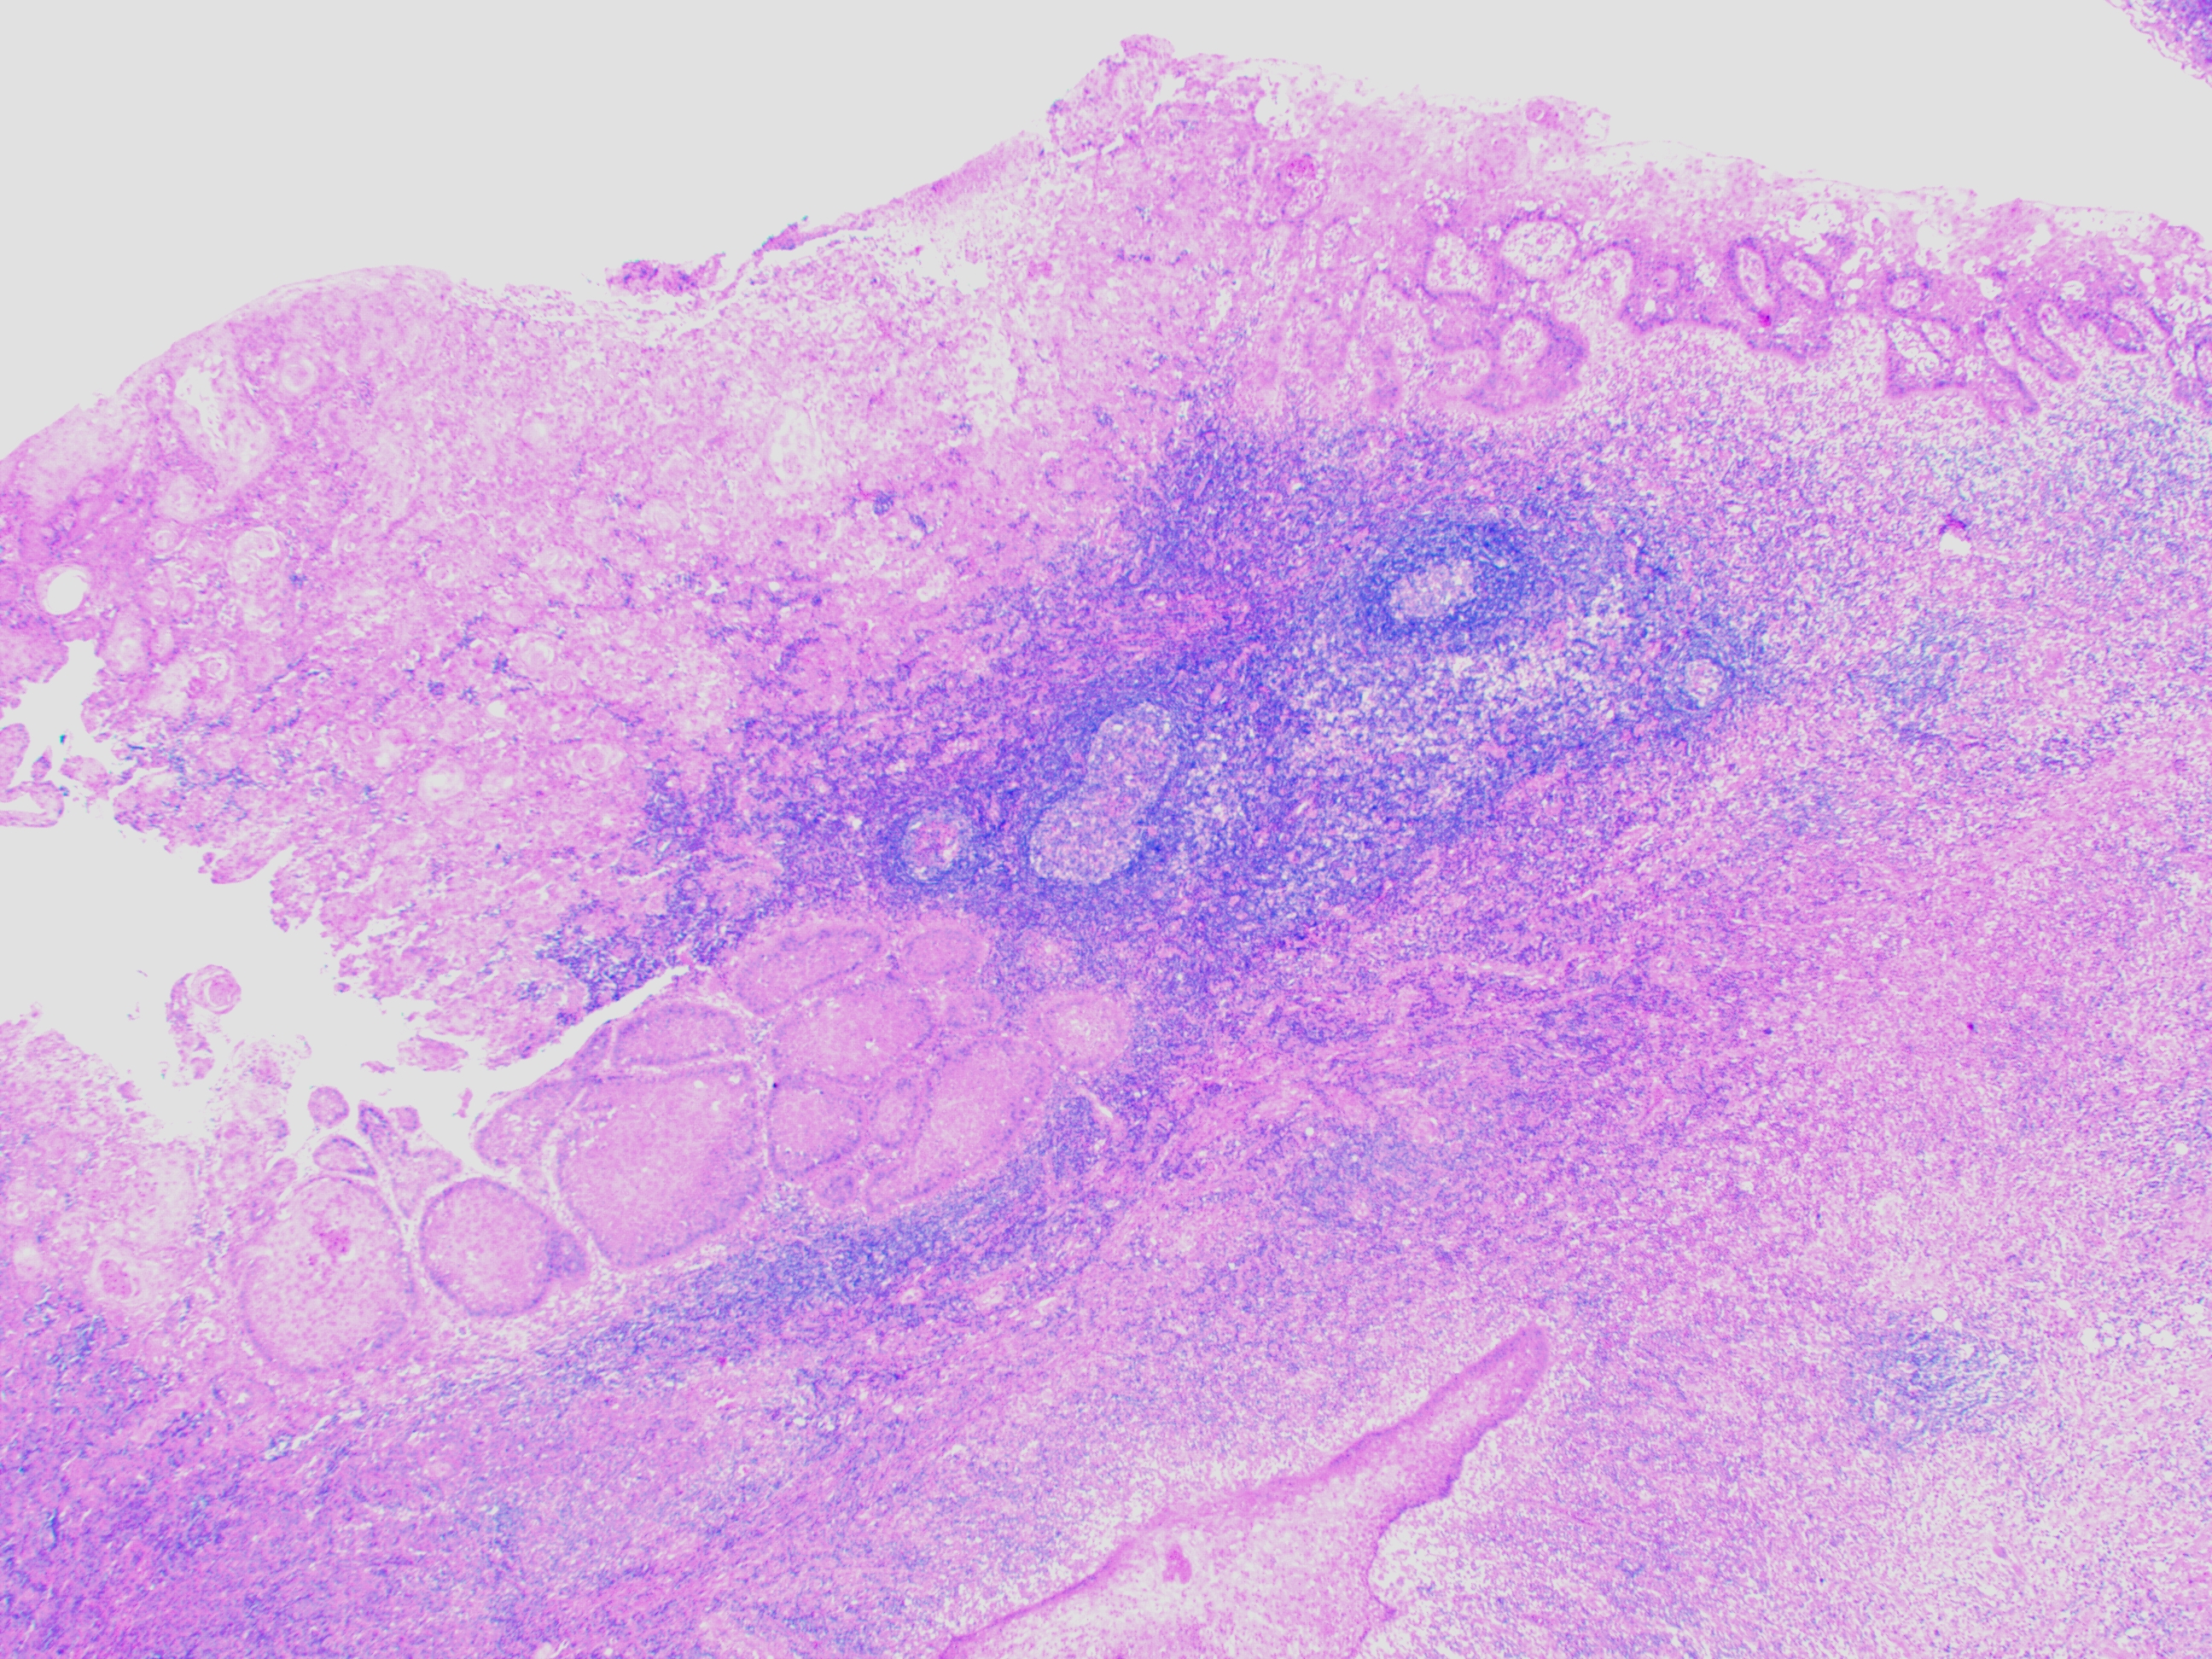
(H&E, original magnification x20)
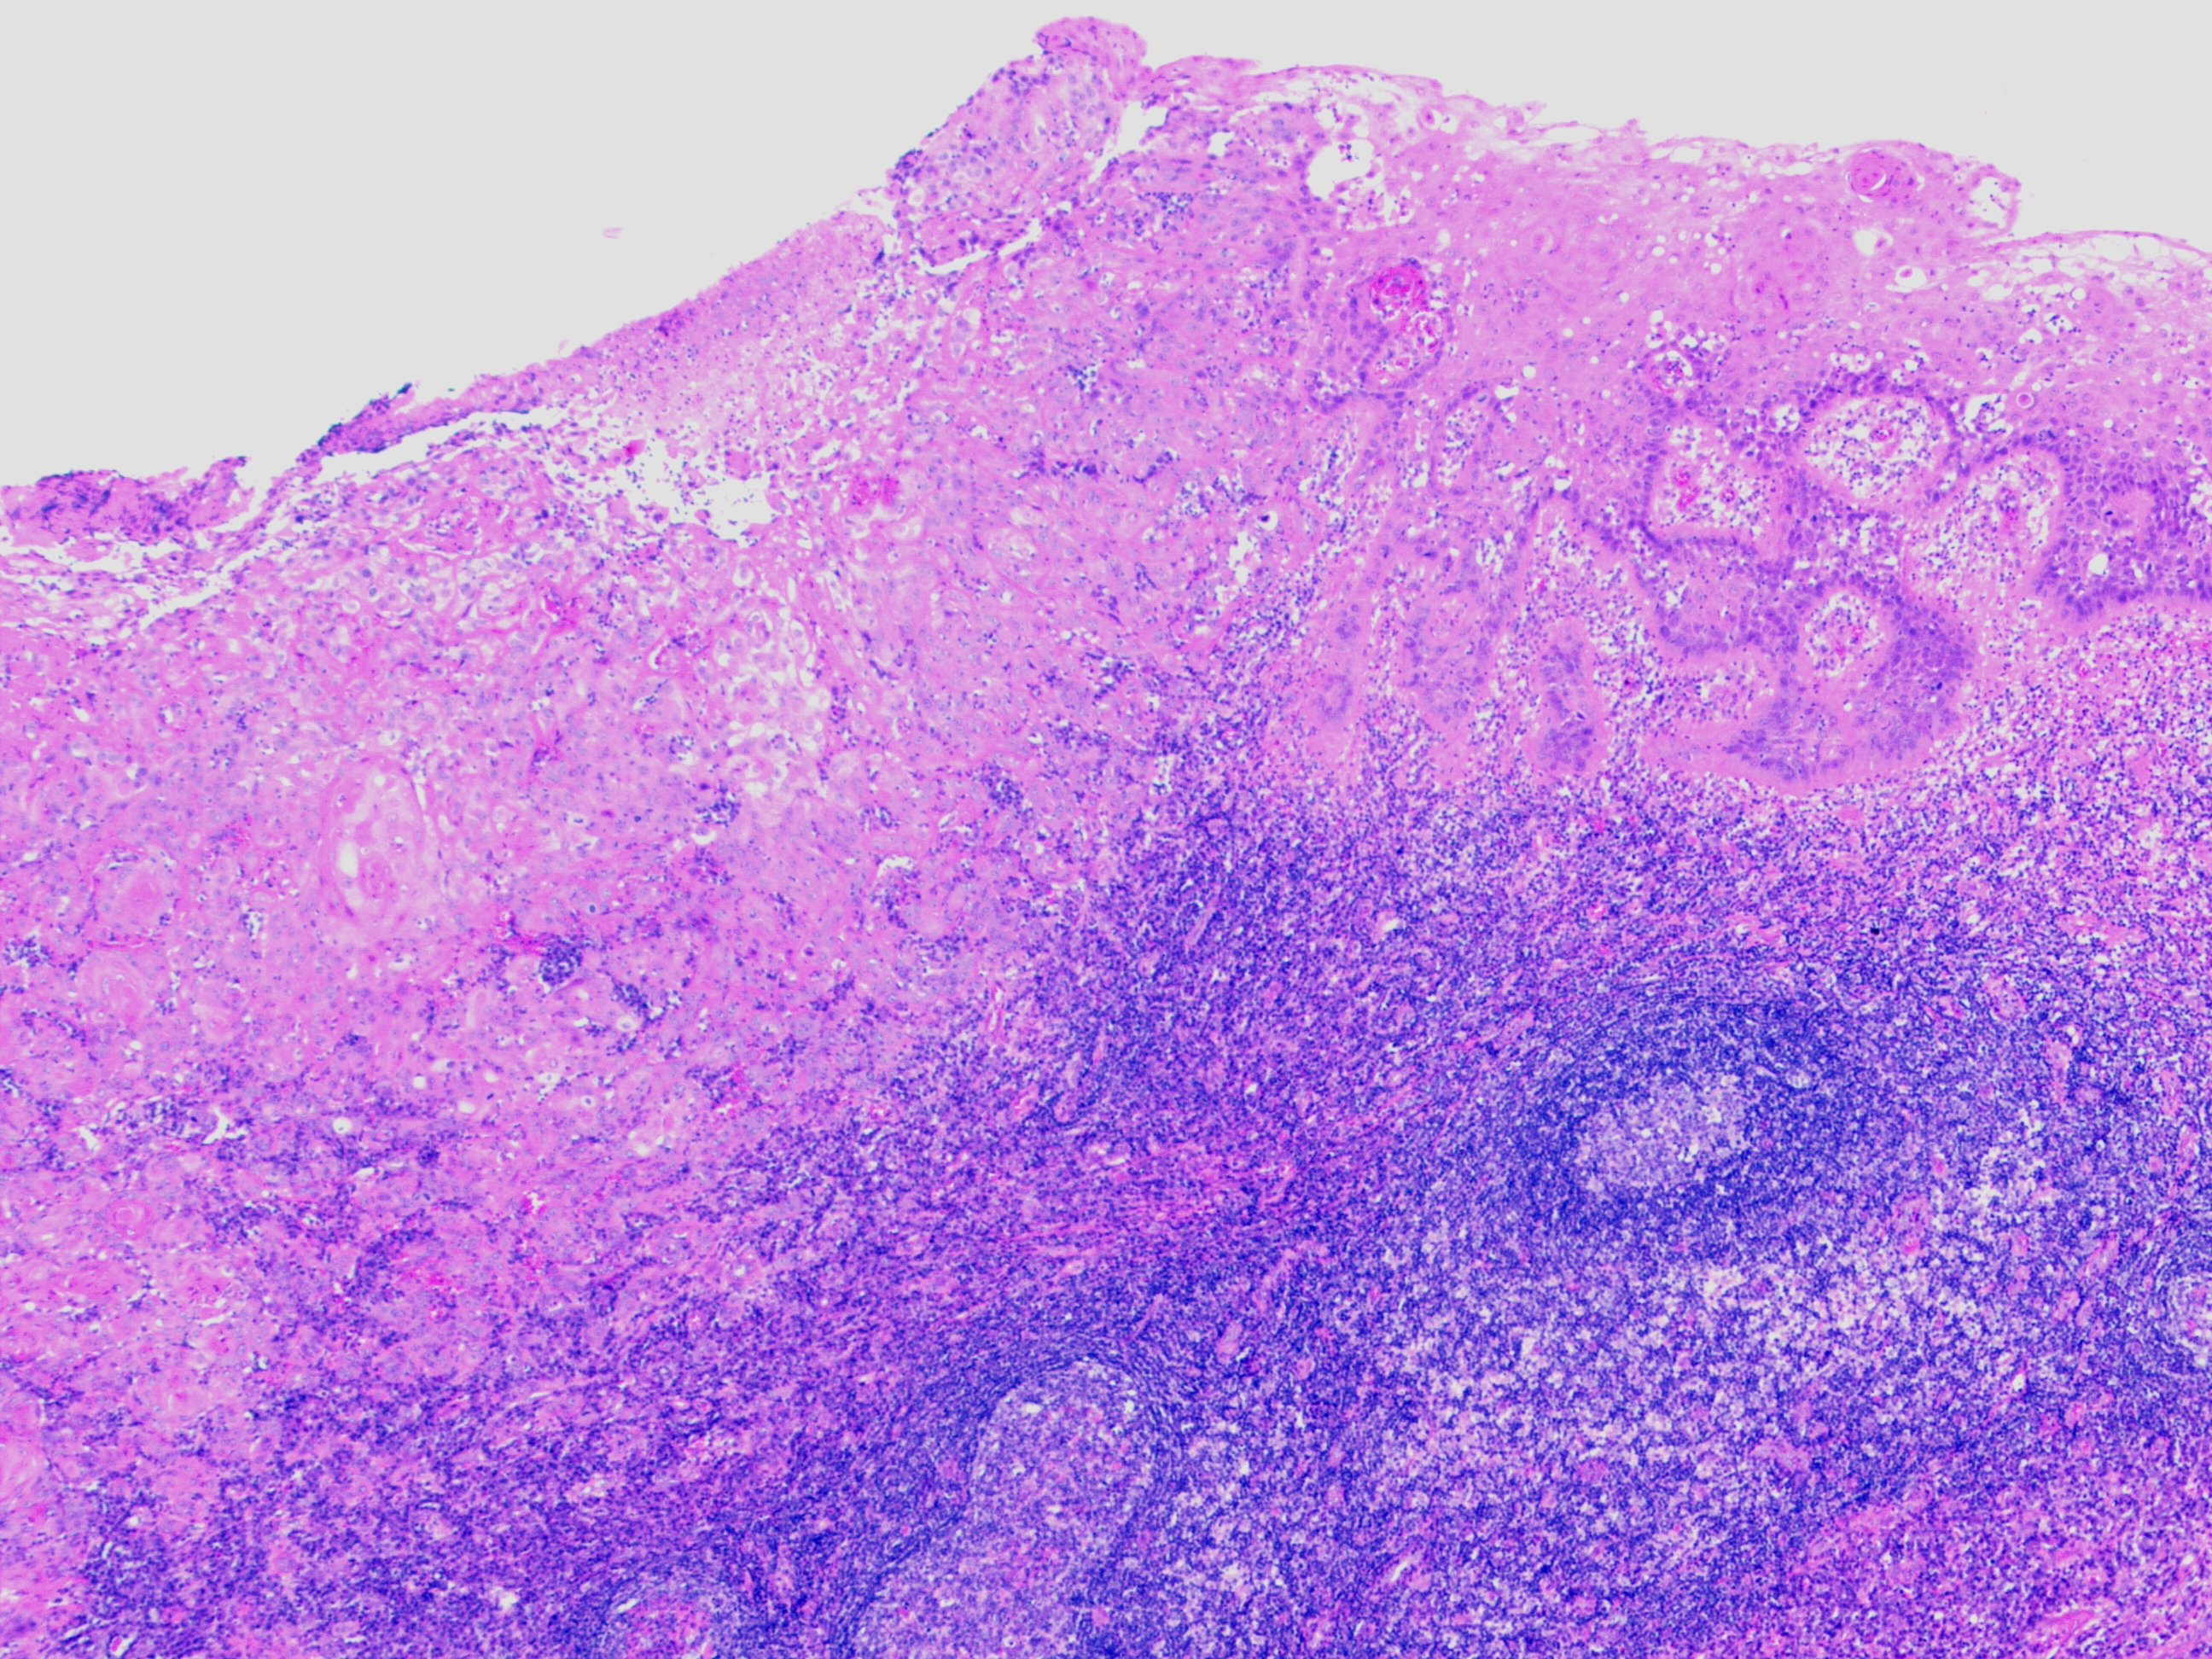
(H&E, original magnification x40)
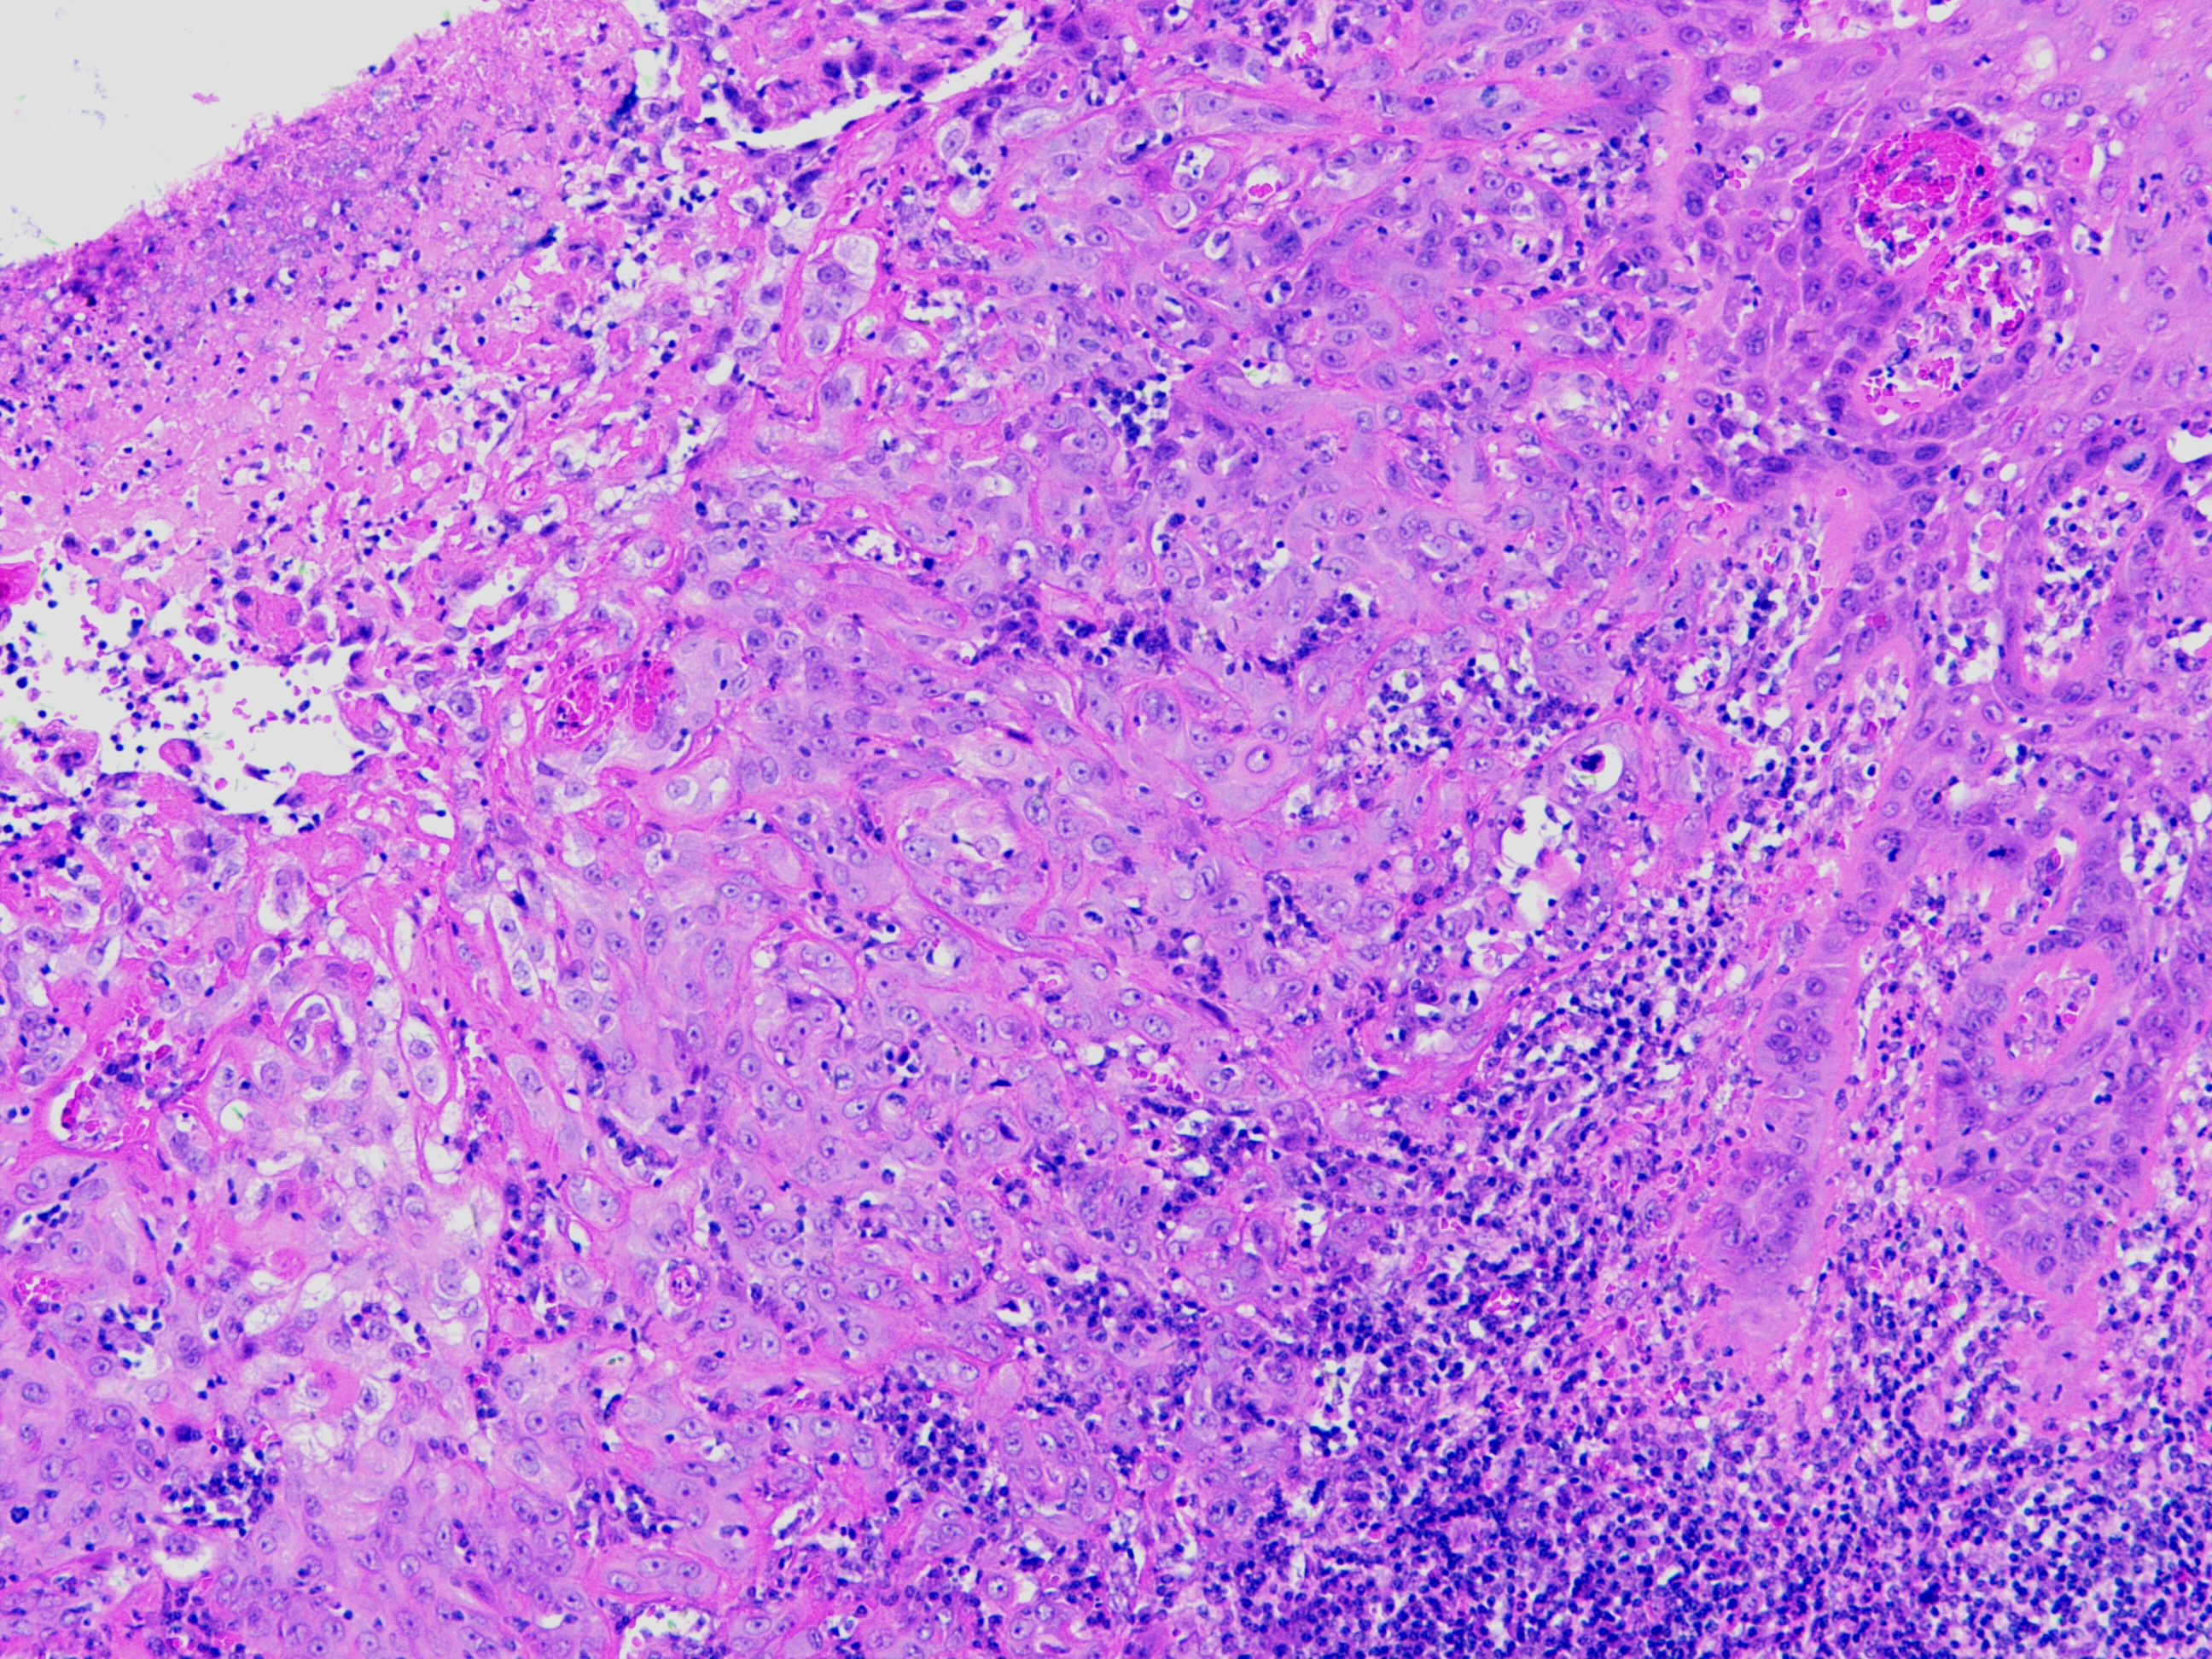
(H&E, original magnification x100)
Light microscopy, hematoxylin and eosin stain, tissue from the tongue. In view is the lesion.
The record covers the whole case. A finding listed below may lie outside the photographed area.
The tumor was diagnosed as oral squamous cell carcinoma, moderately differentiated. The patient's record lists lymph node metastasis. No evidence of perineural invasion or vascular invasion is recorded. The resection margin was recorded as negative.